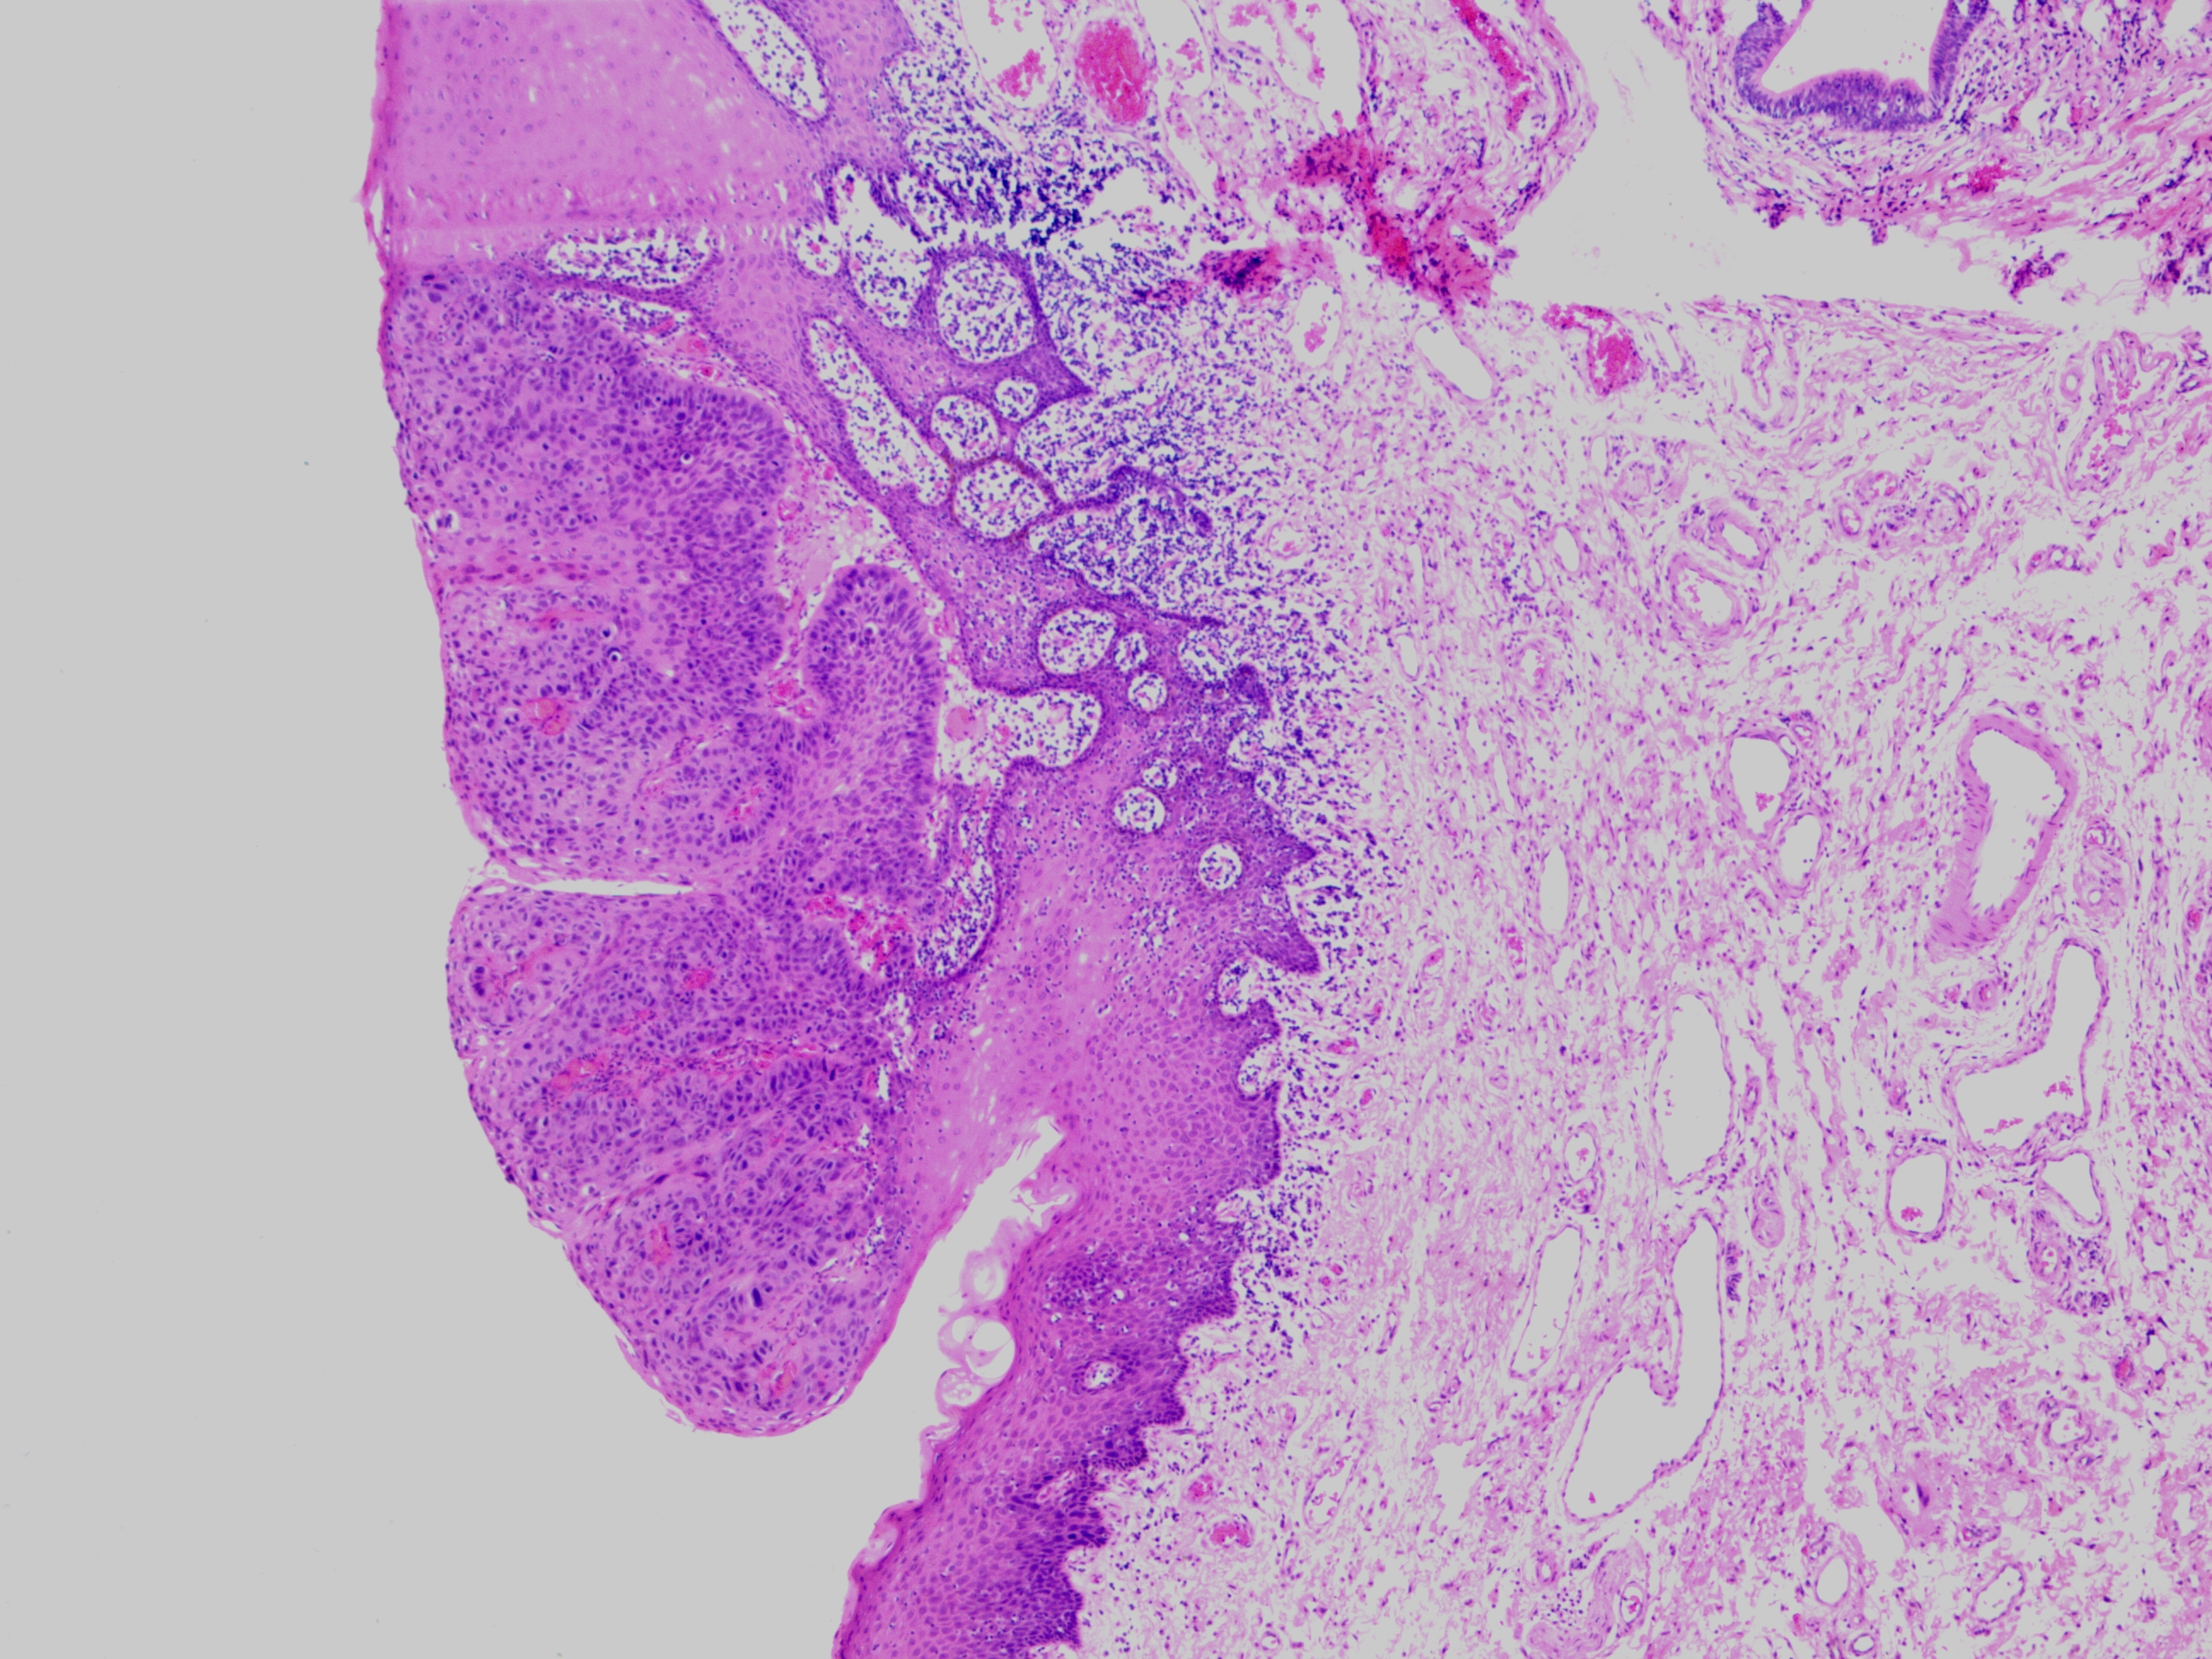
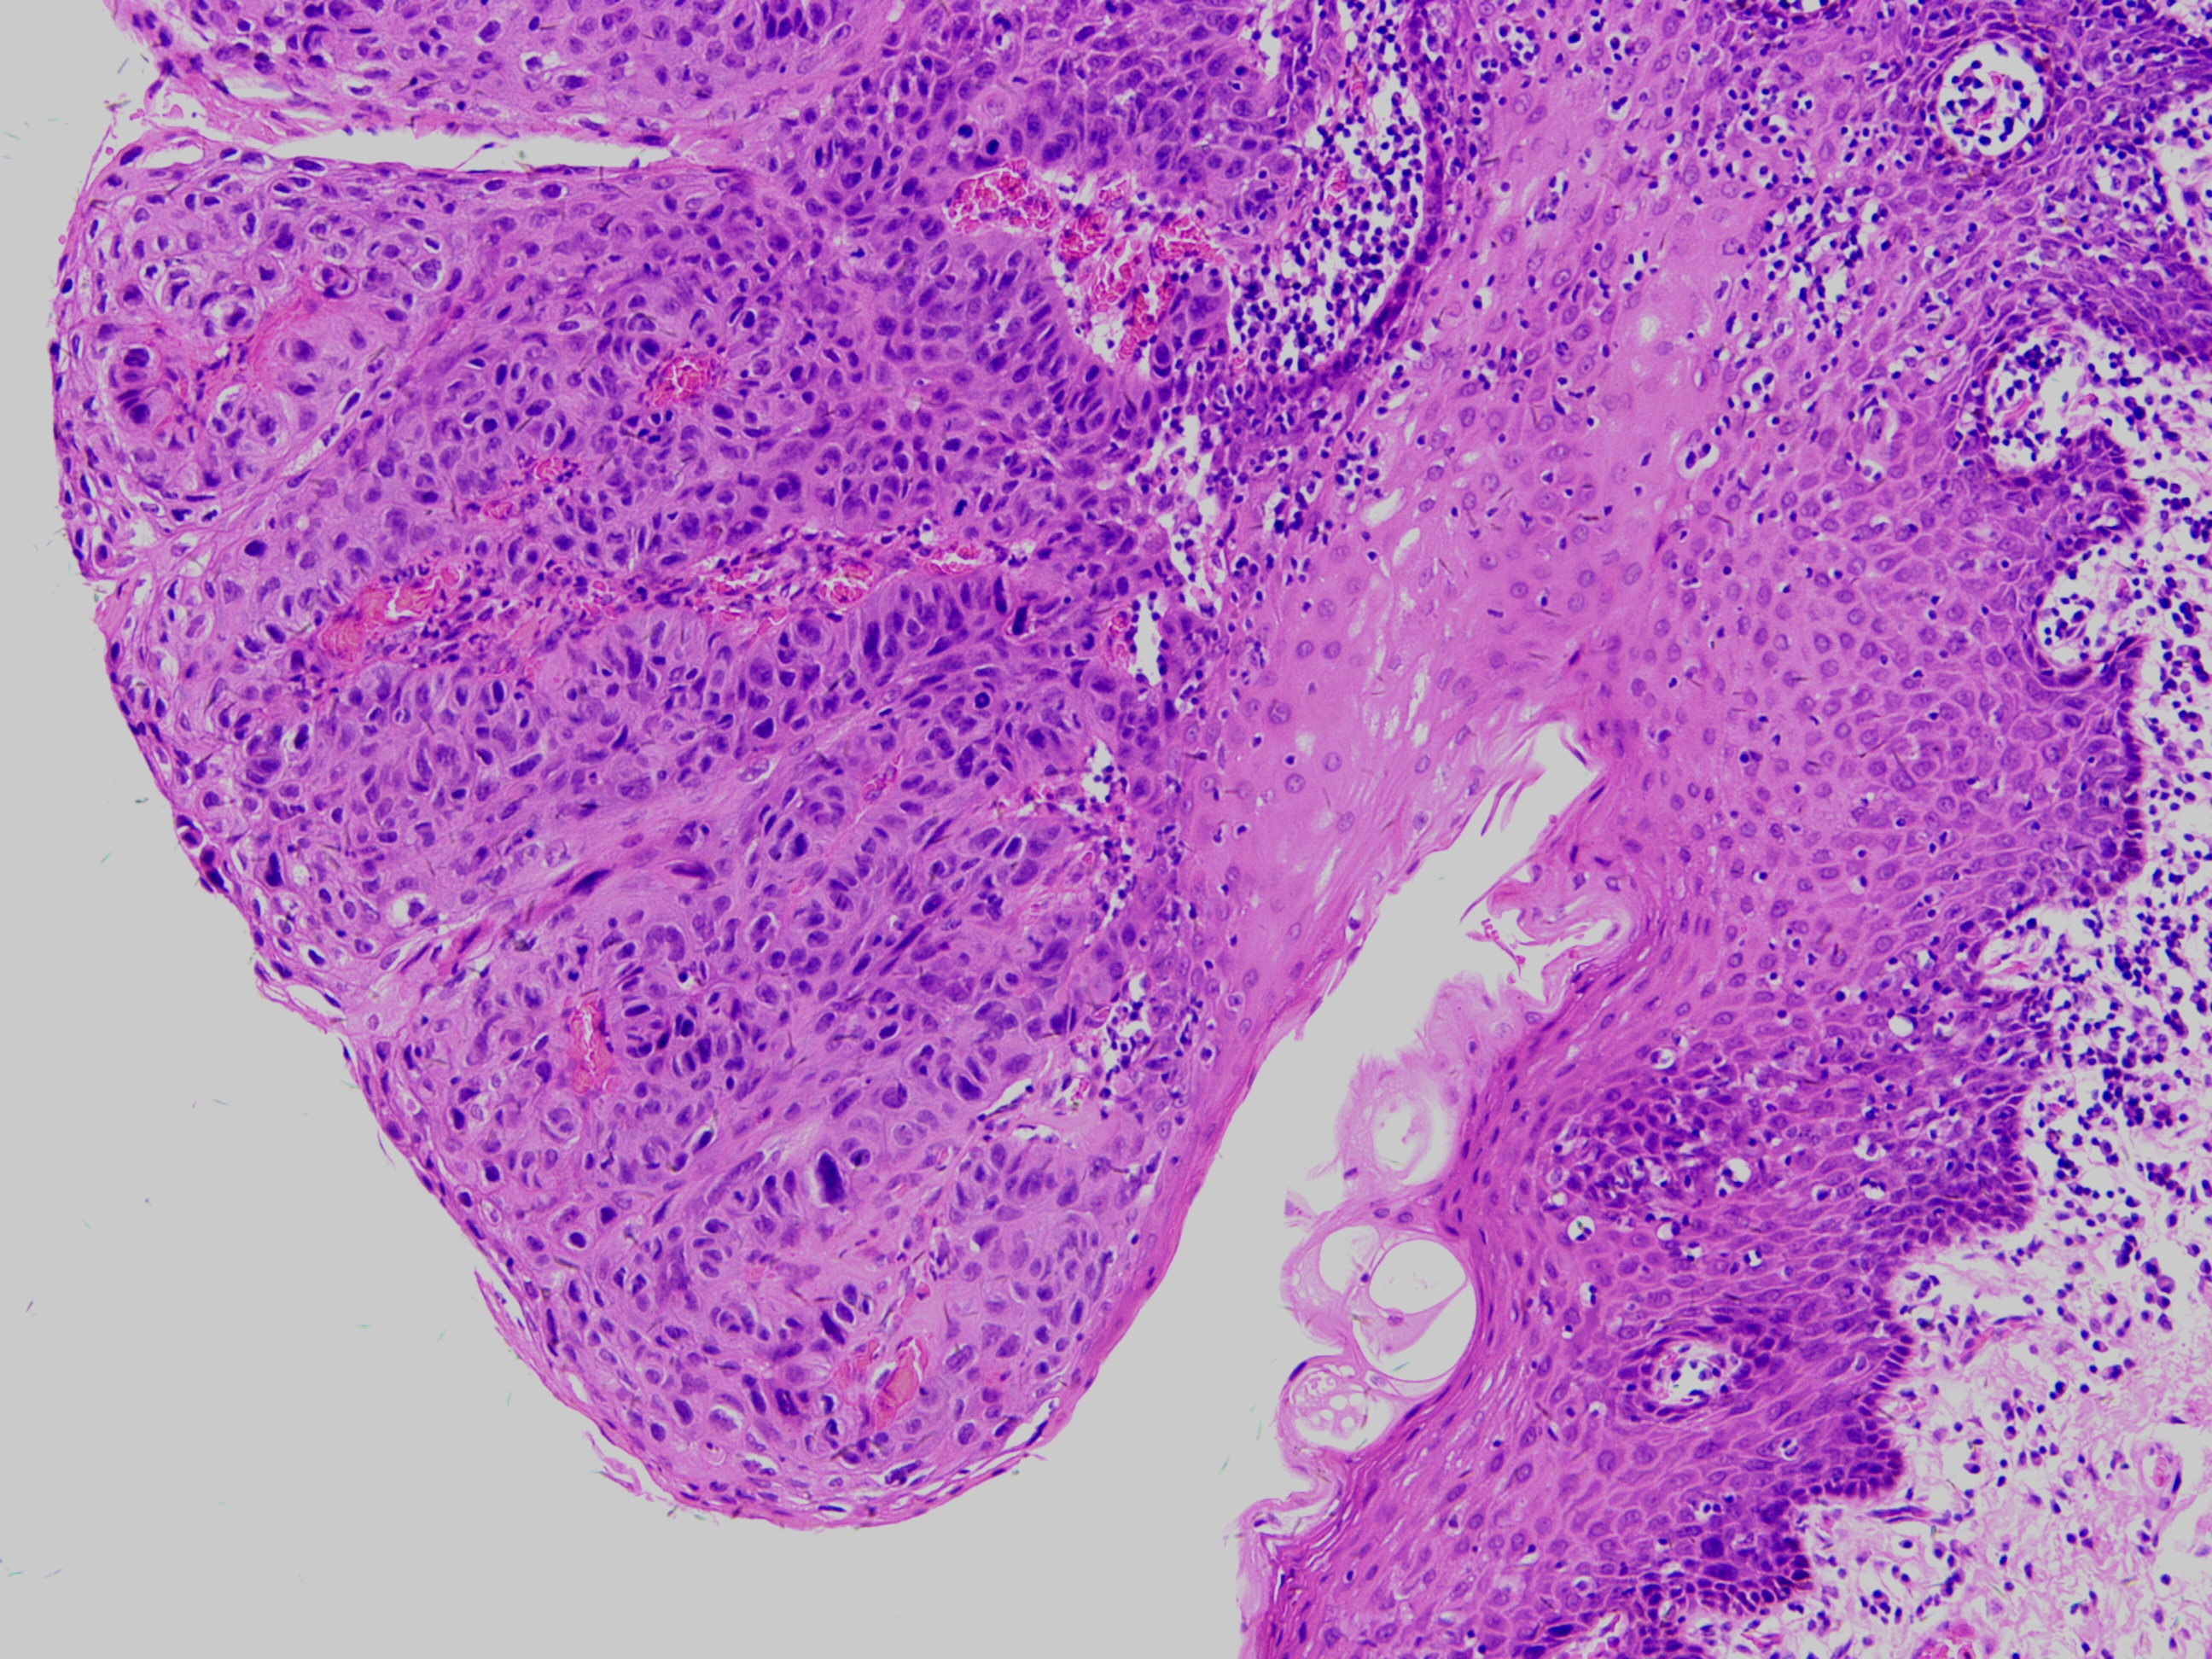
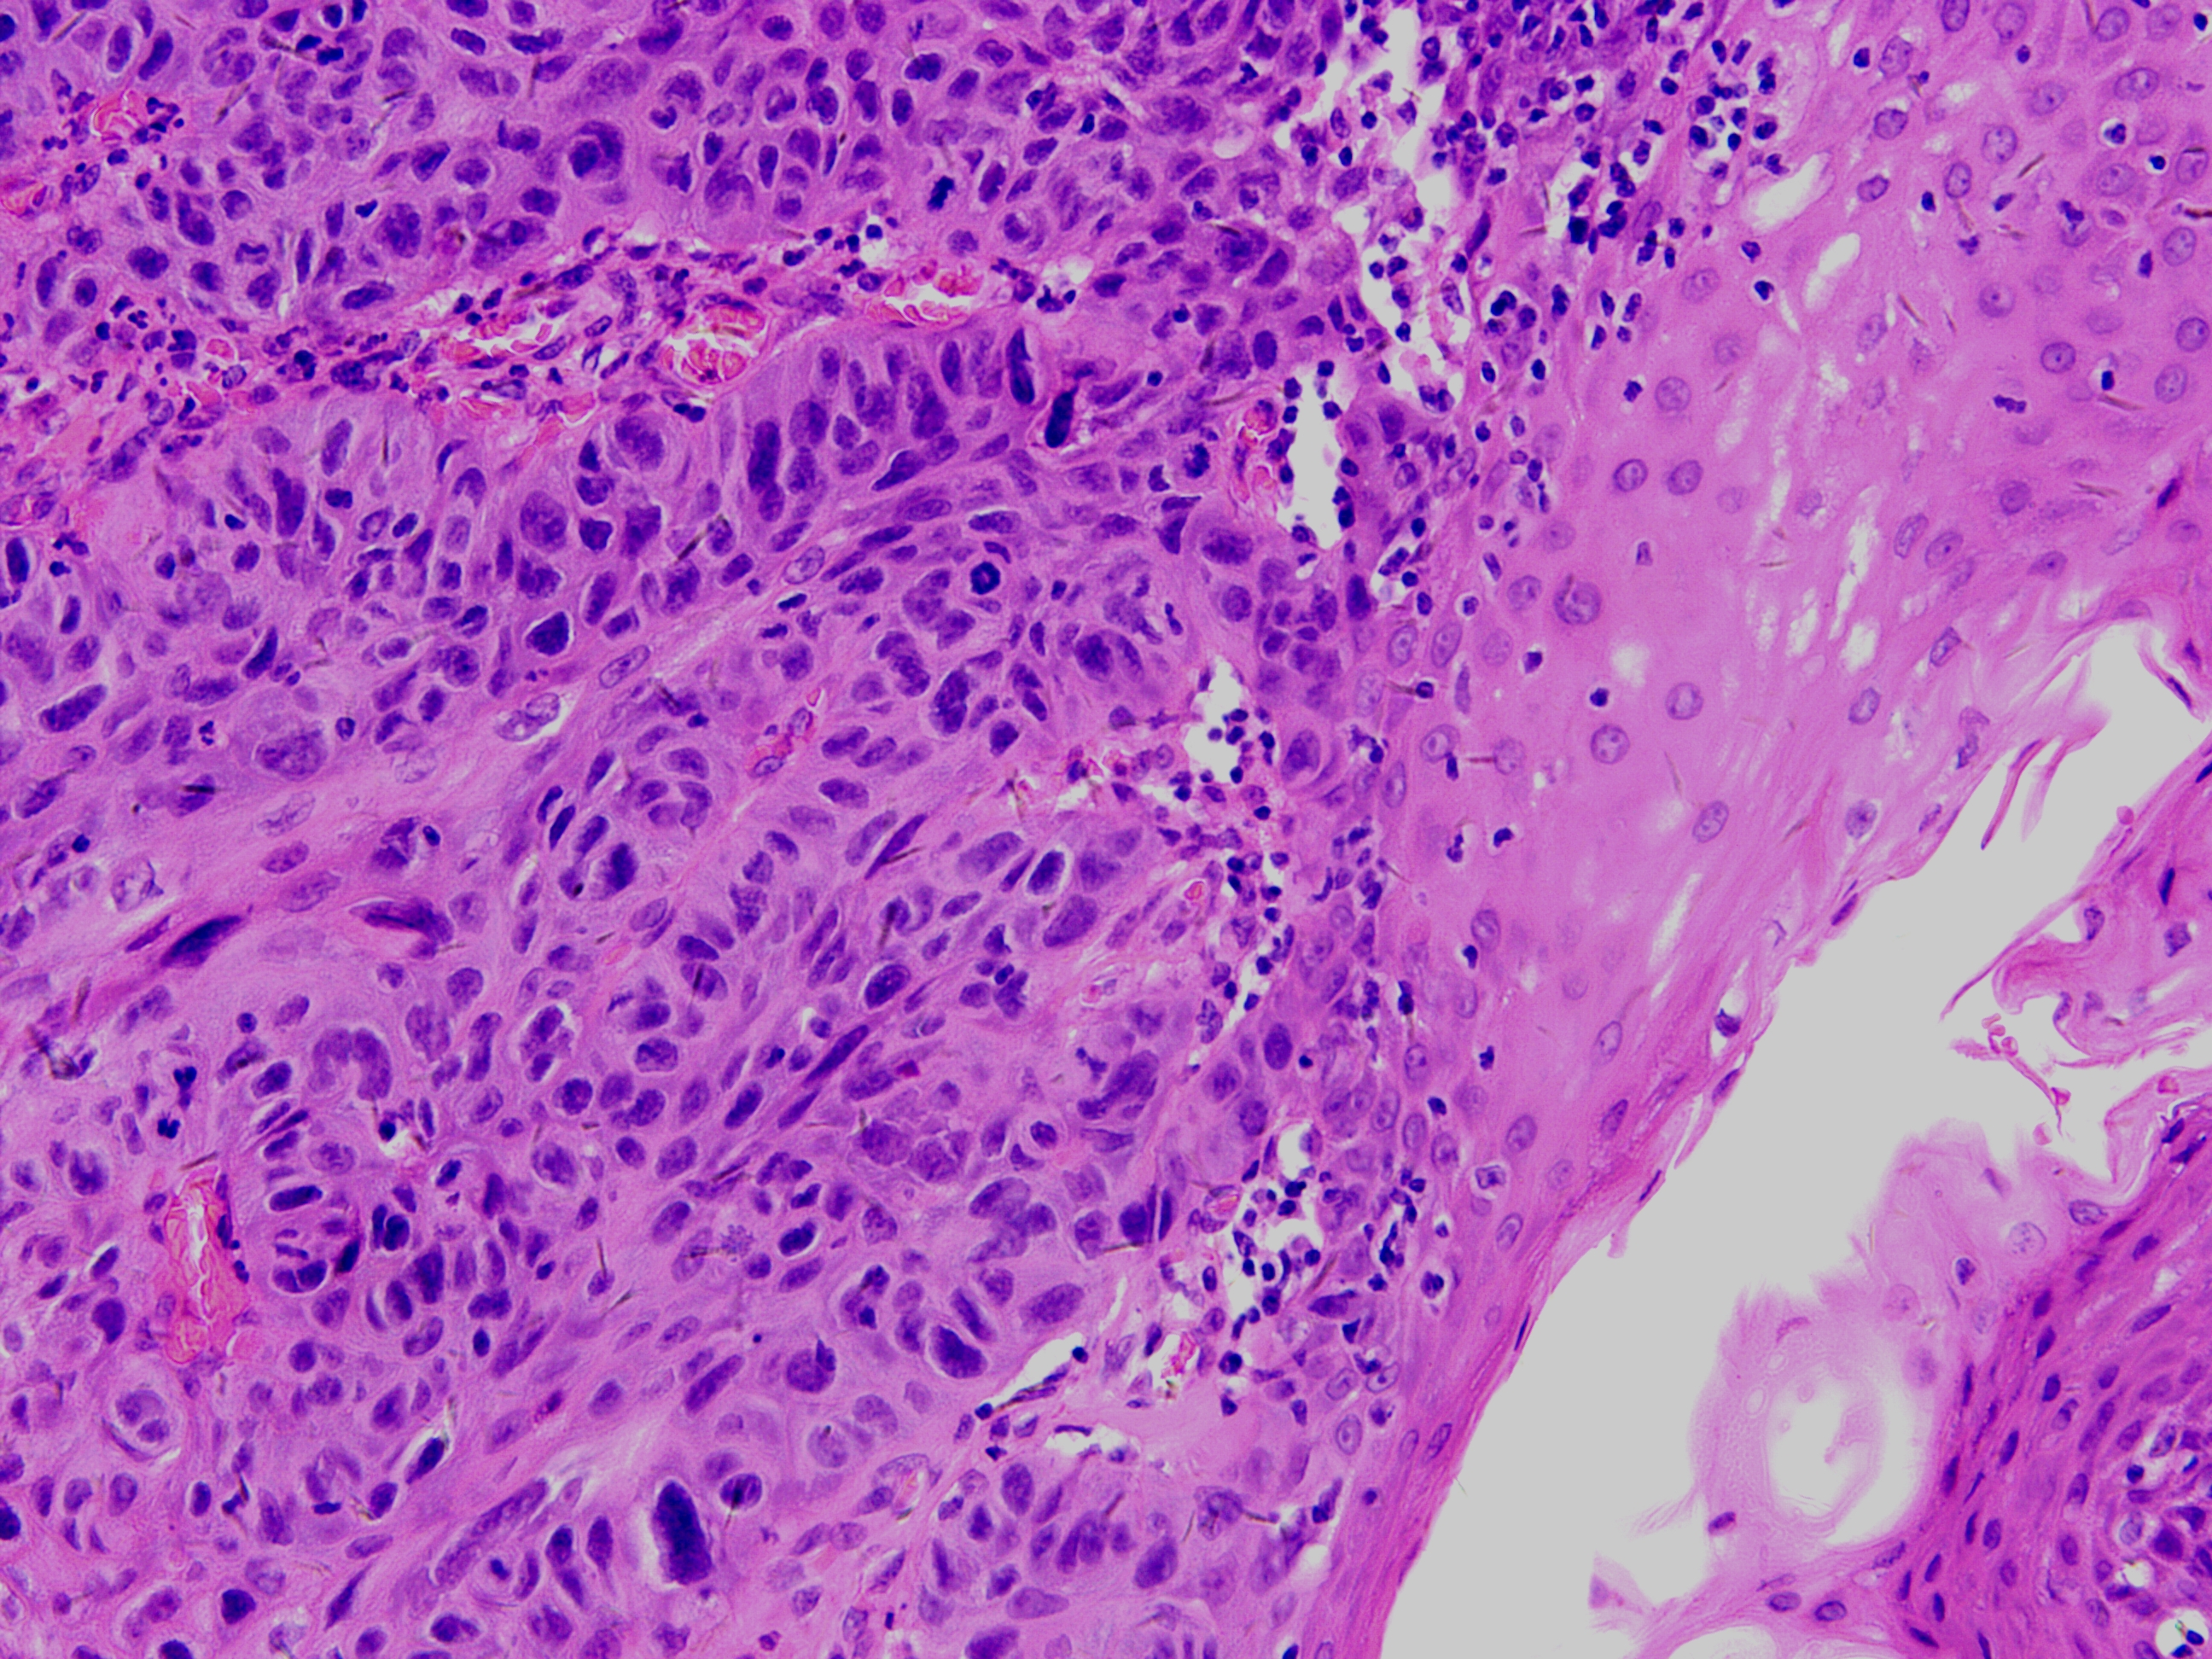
Histology of a lesion of the oral cavity or oropharynx (H&E). The pathologist photographed the lesion at total magnifications of 40×, 100× and 200×, in that order.
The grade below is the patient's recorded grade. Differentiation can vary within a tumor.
Diagnosis: squamous cell carcinoma
Histologic grade: moderately differentiated